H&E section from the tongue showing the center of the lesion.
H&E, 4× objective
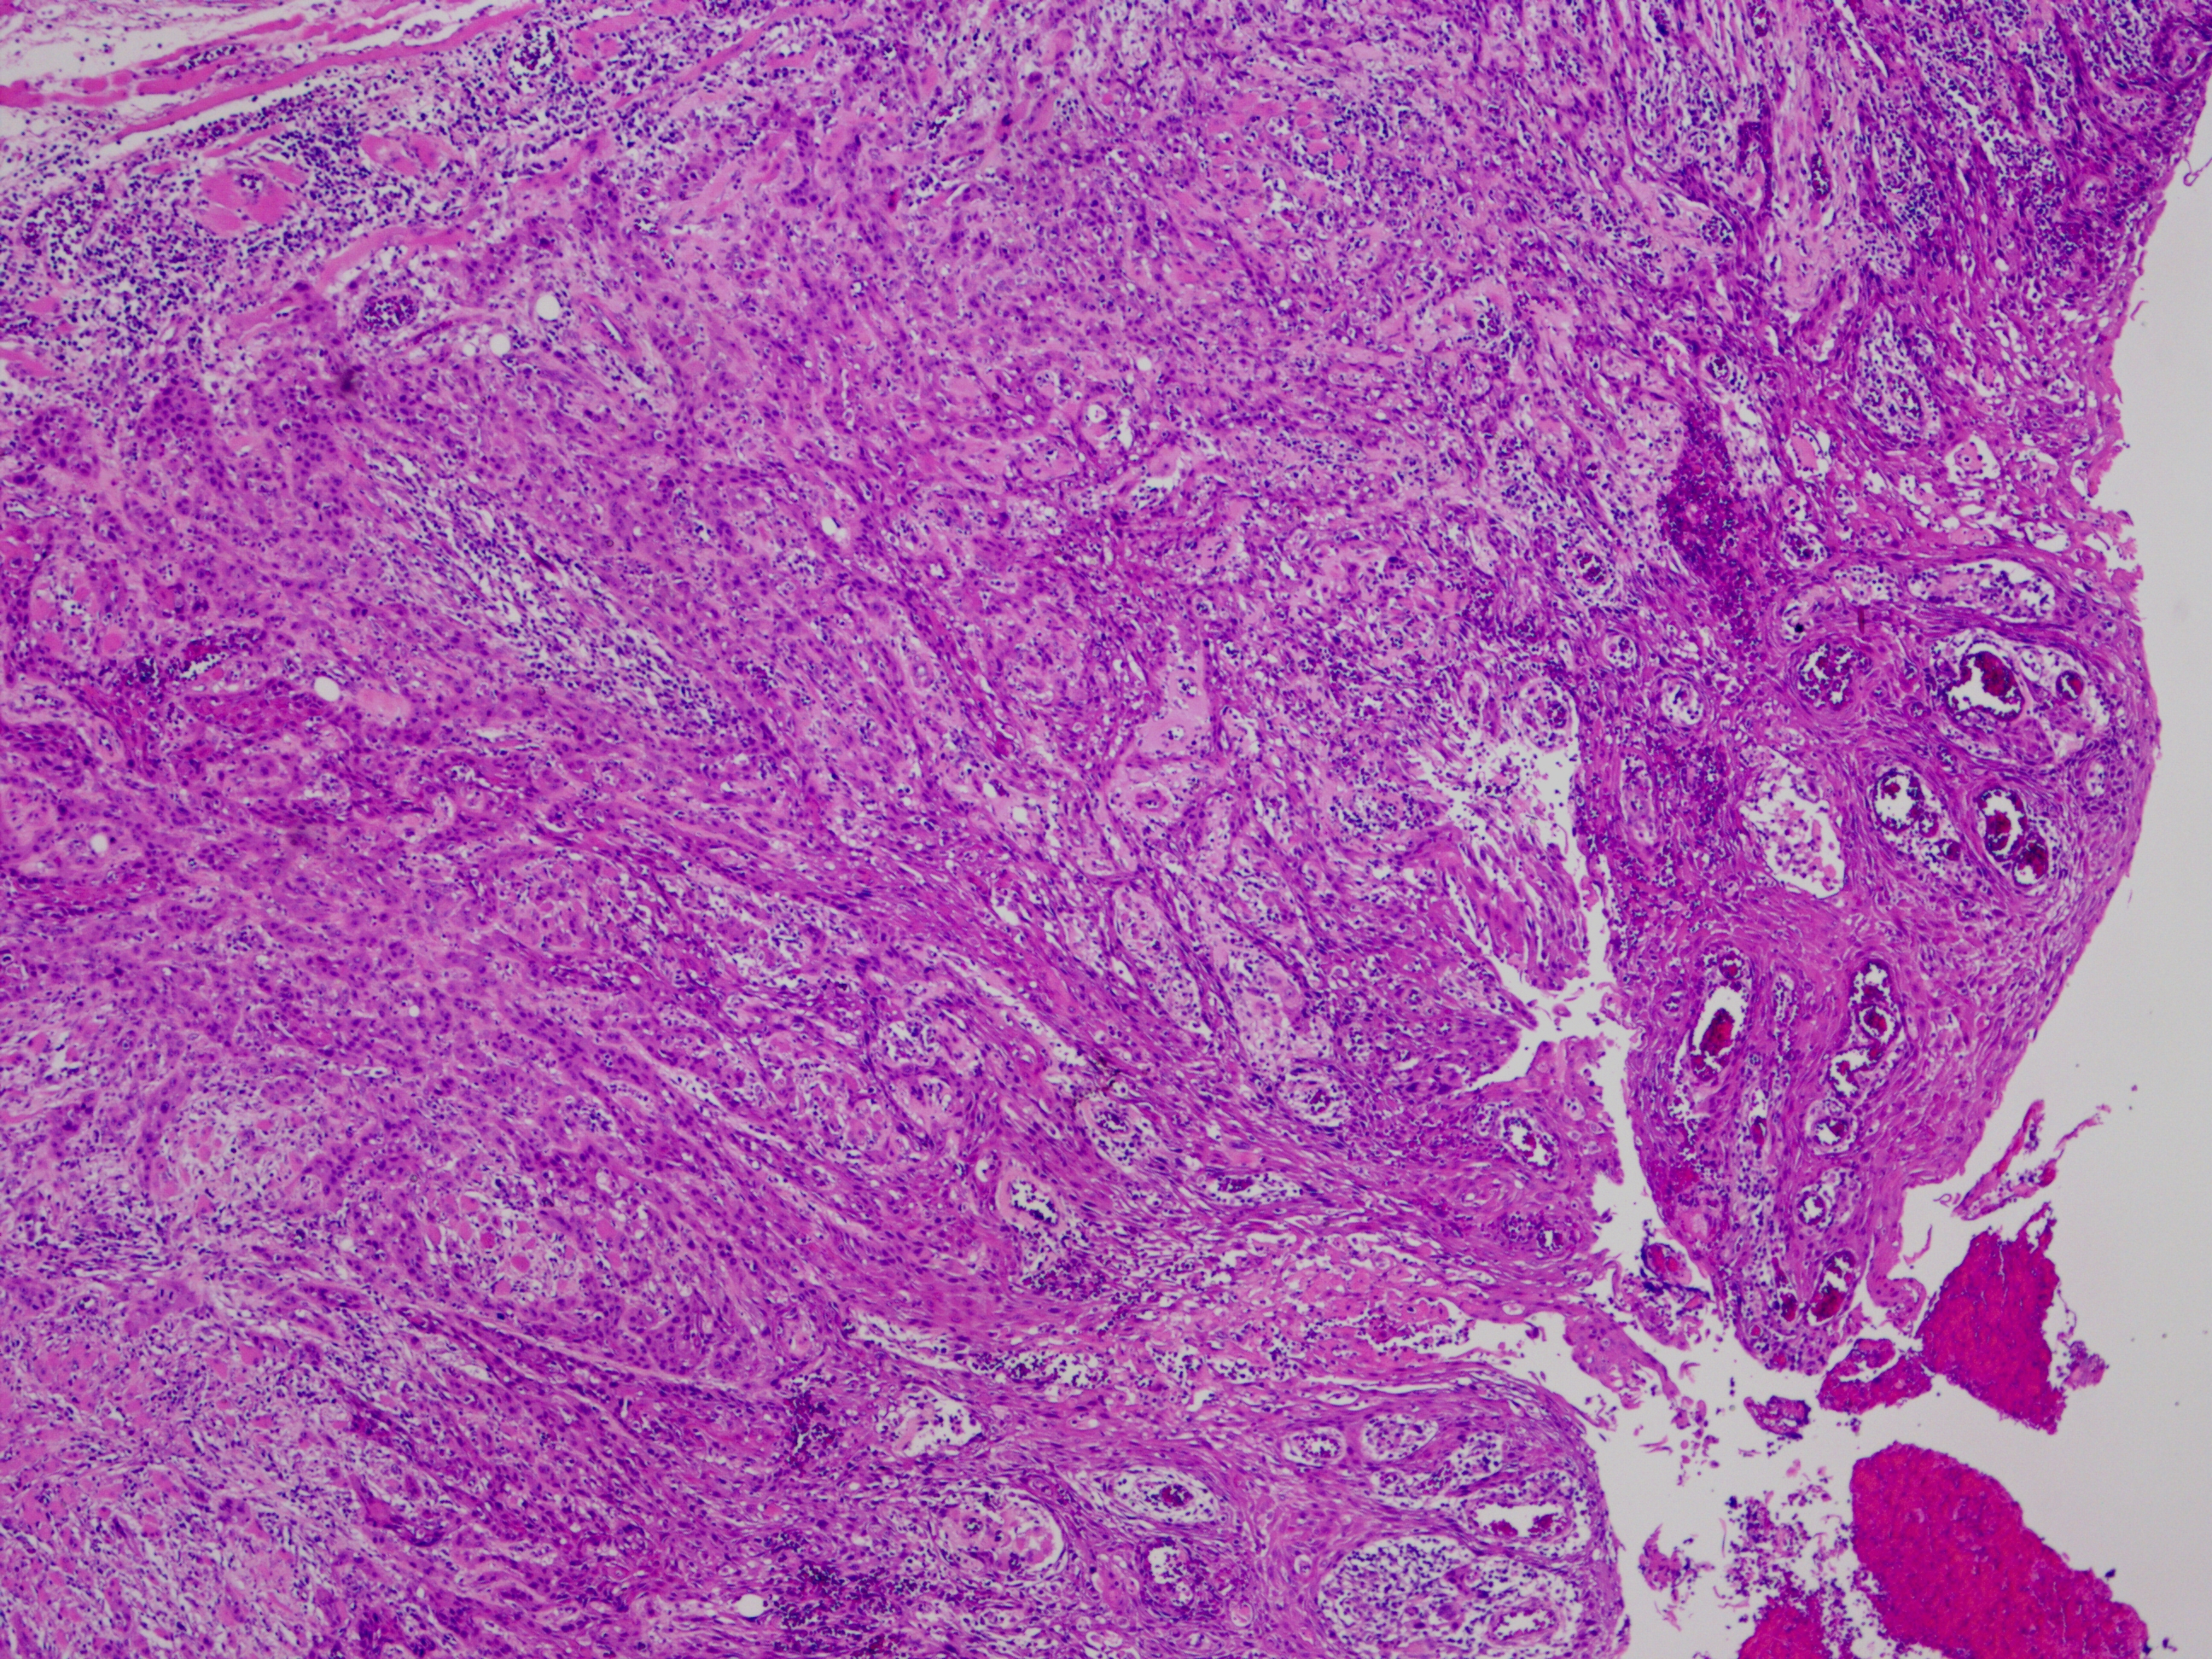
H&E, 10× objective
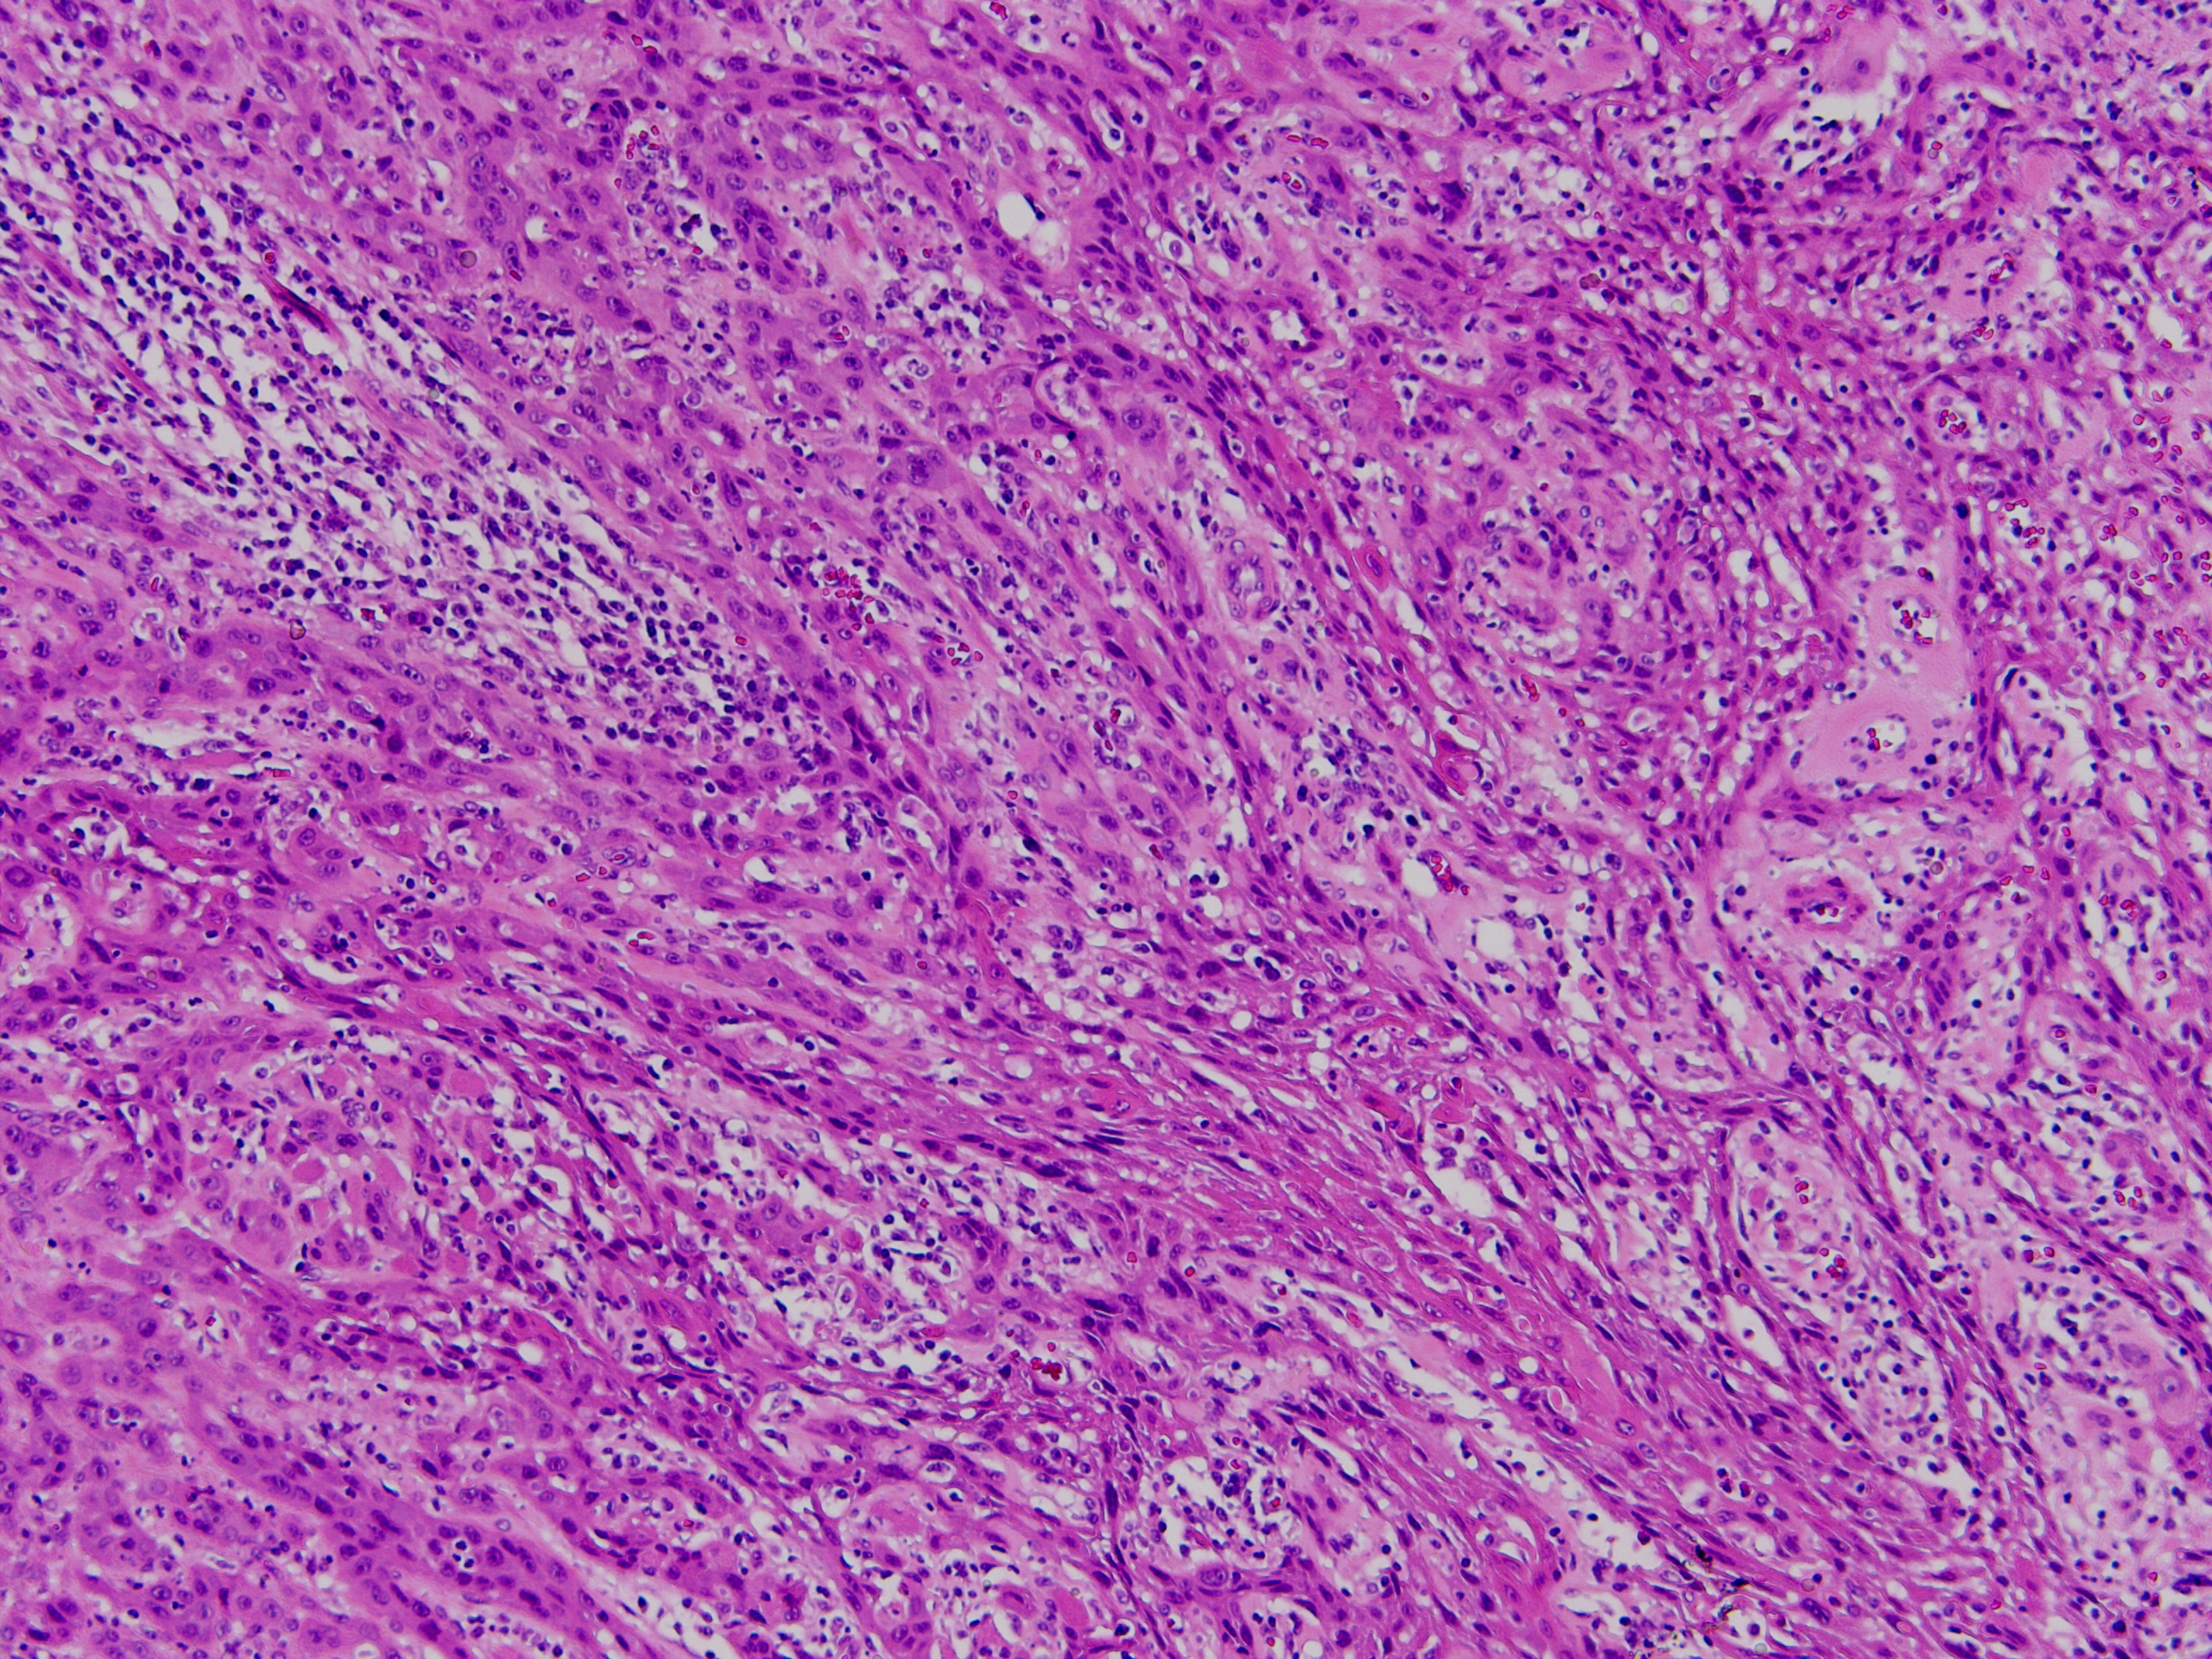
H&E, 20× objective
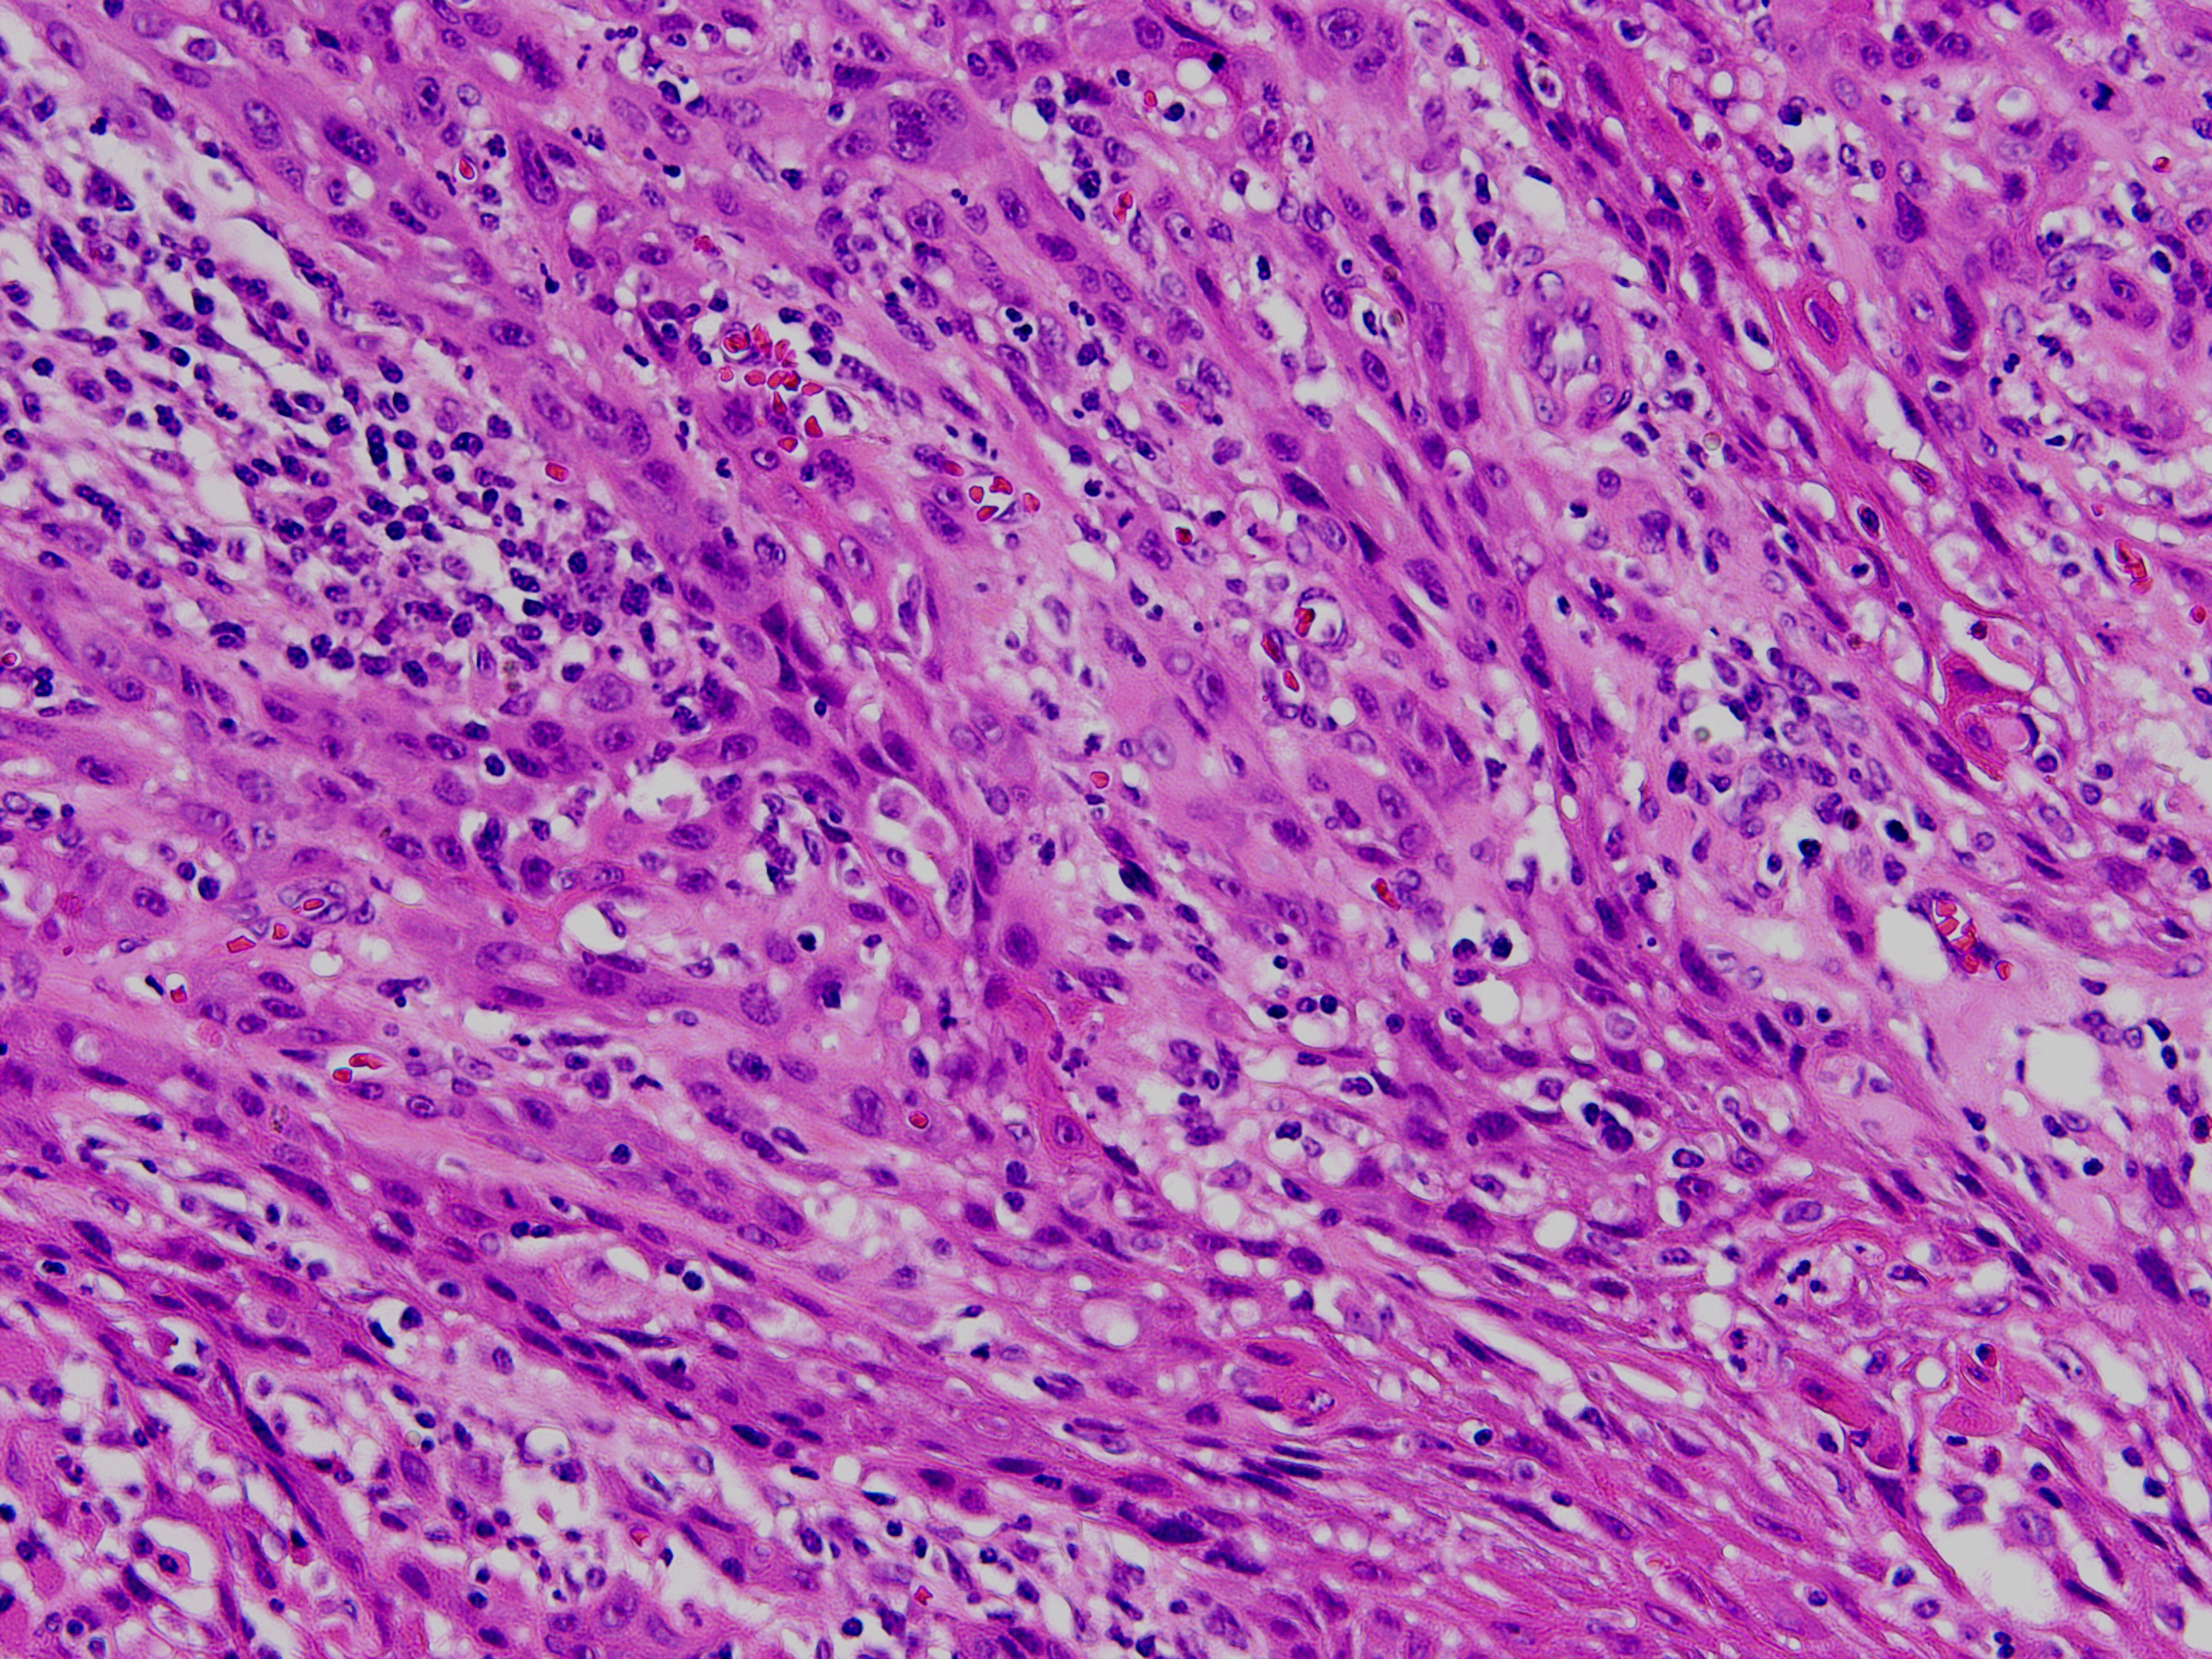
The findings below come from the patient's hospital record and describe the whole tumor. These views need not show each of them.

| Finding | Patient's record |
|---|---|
| Diagnosis | oral squamous cell carcinoma |
| Histologic grade | poorly differentiated |
| Vascular invasion | not recorded |
| Perineural invasion | recorded |
| Lymph node metastasis | not recorded |
| Surgical margin | negative |